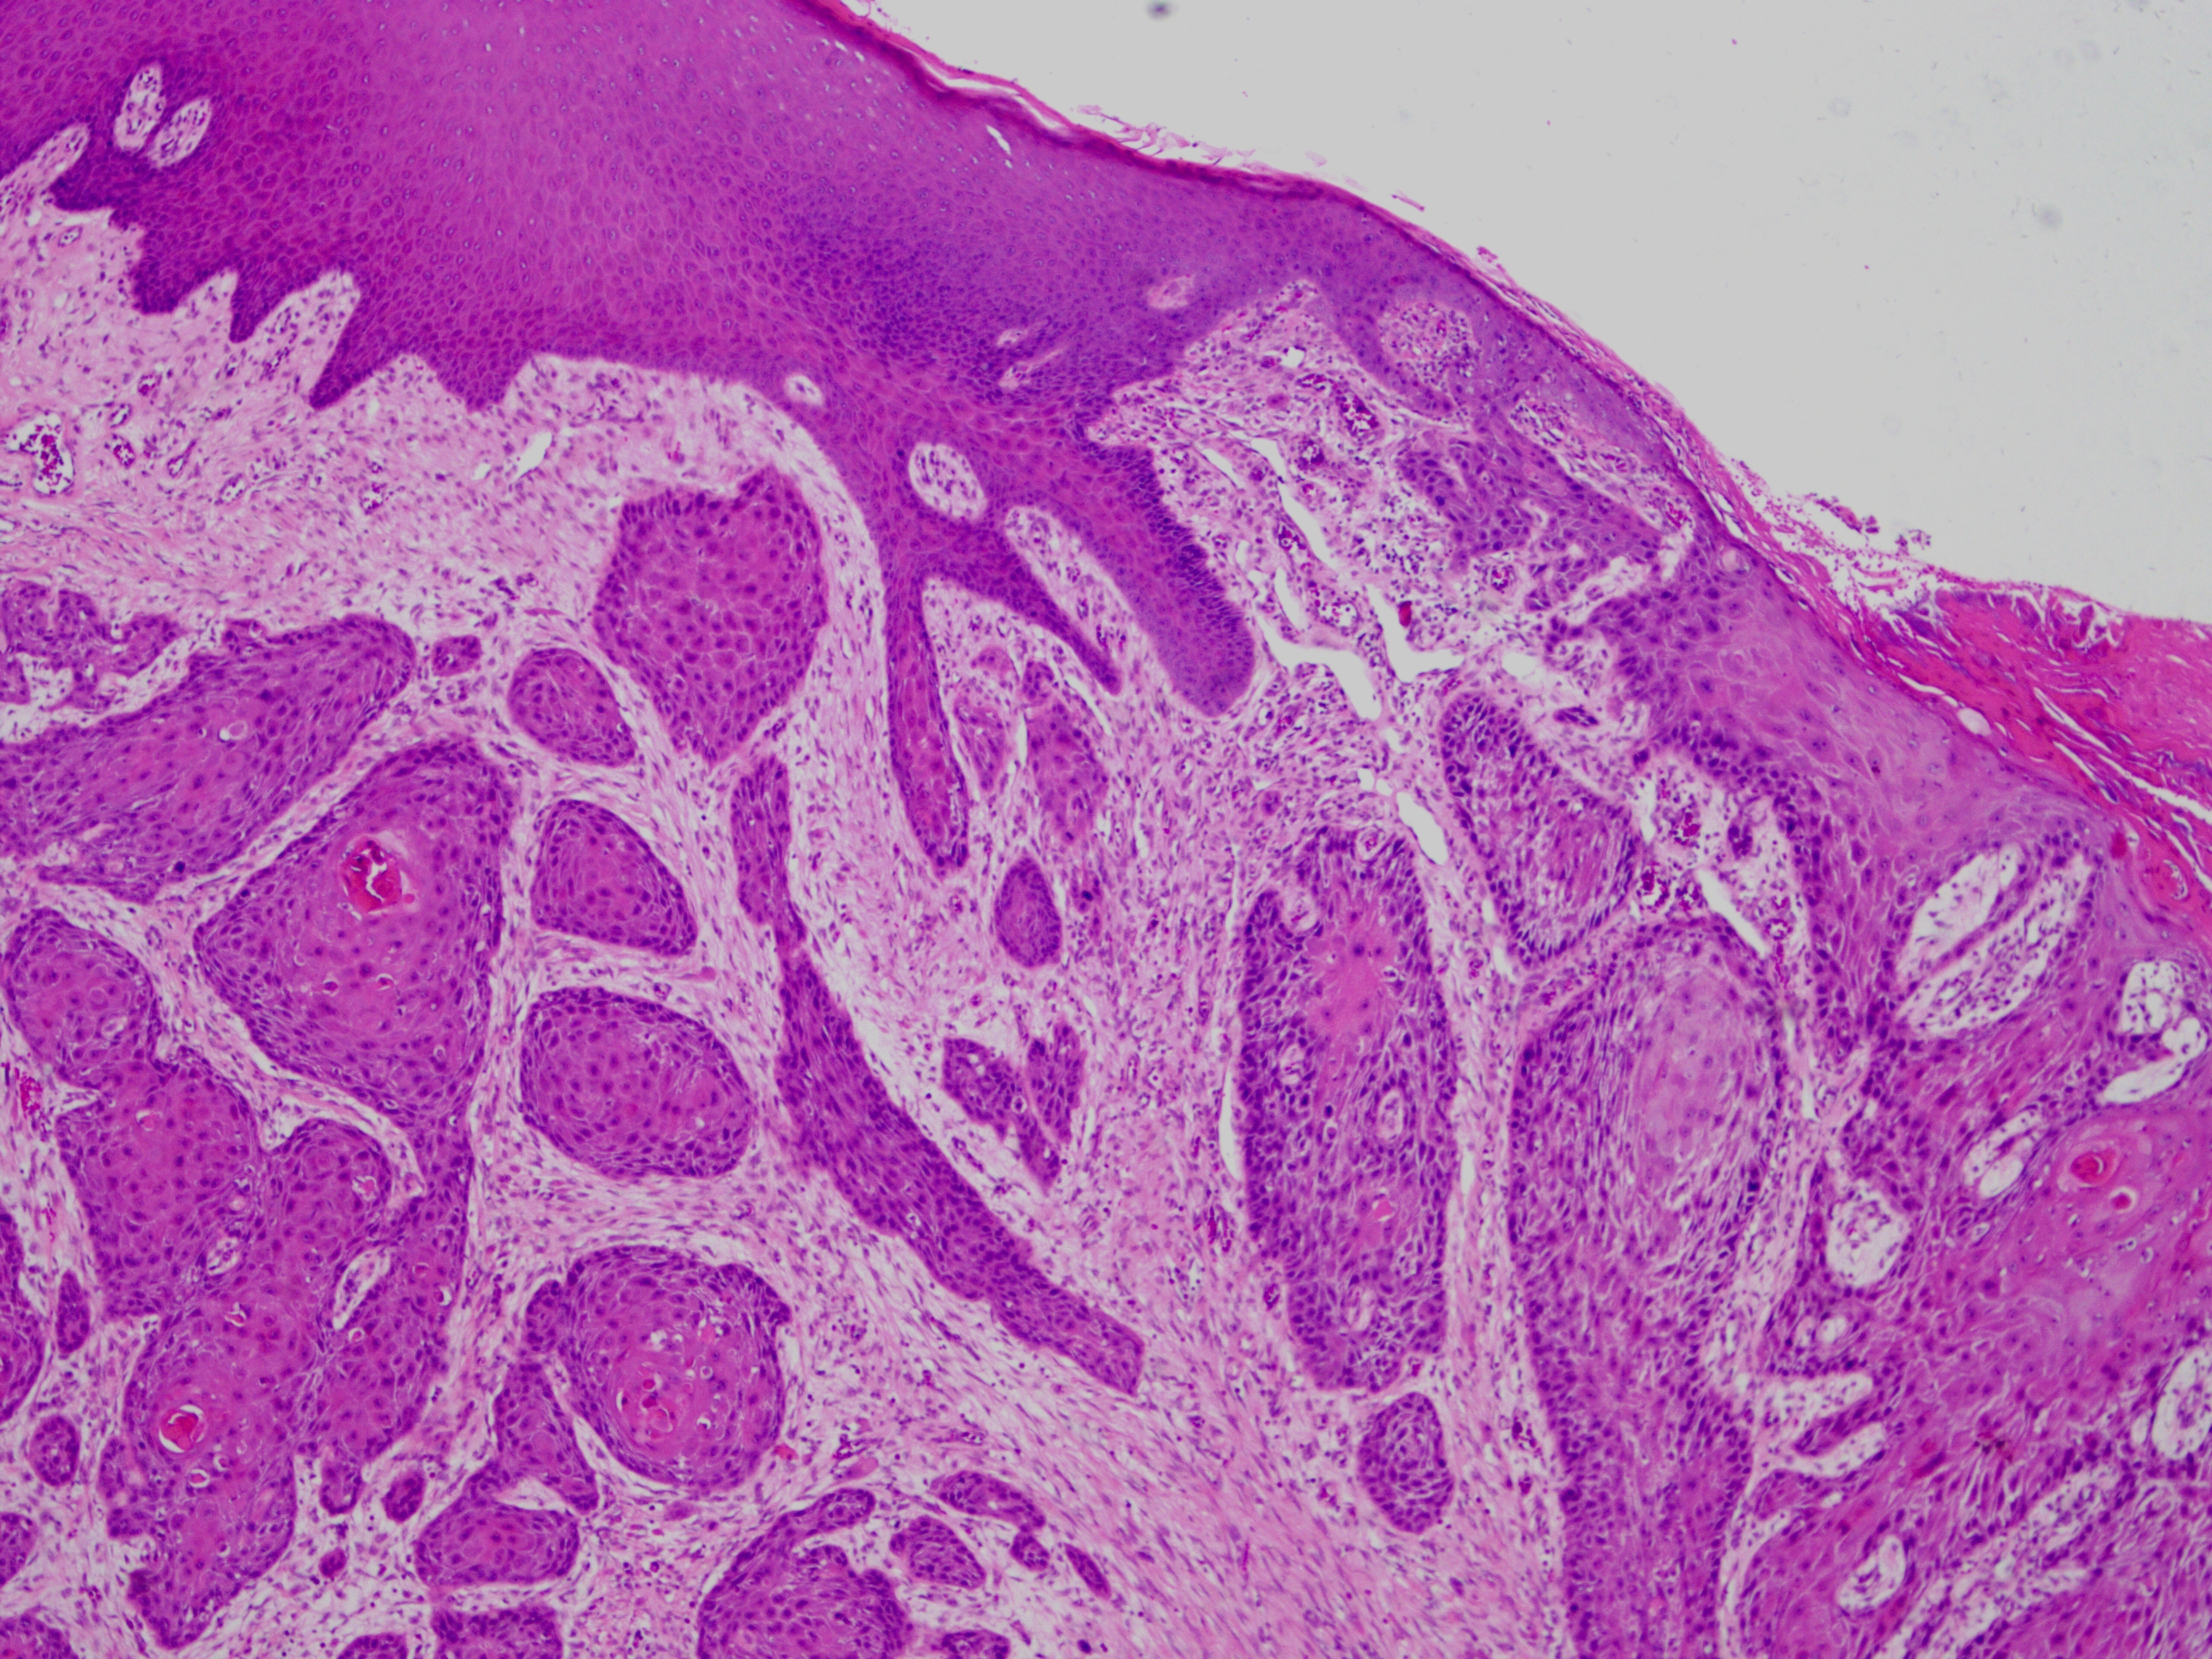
Image 1: H&E stain, 4× objective.
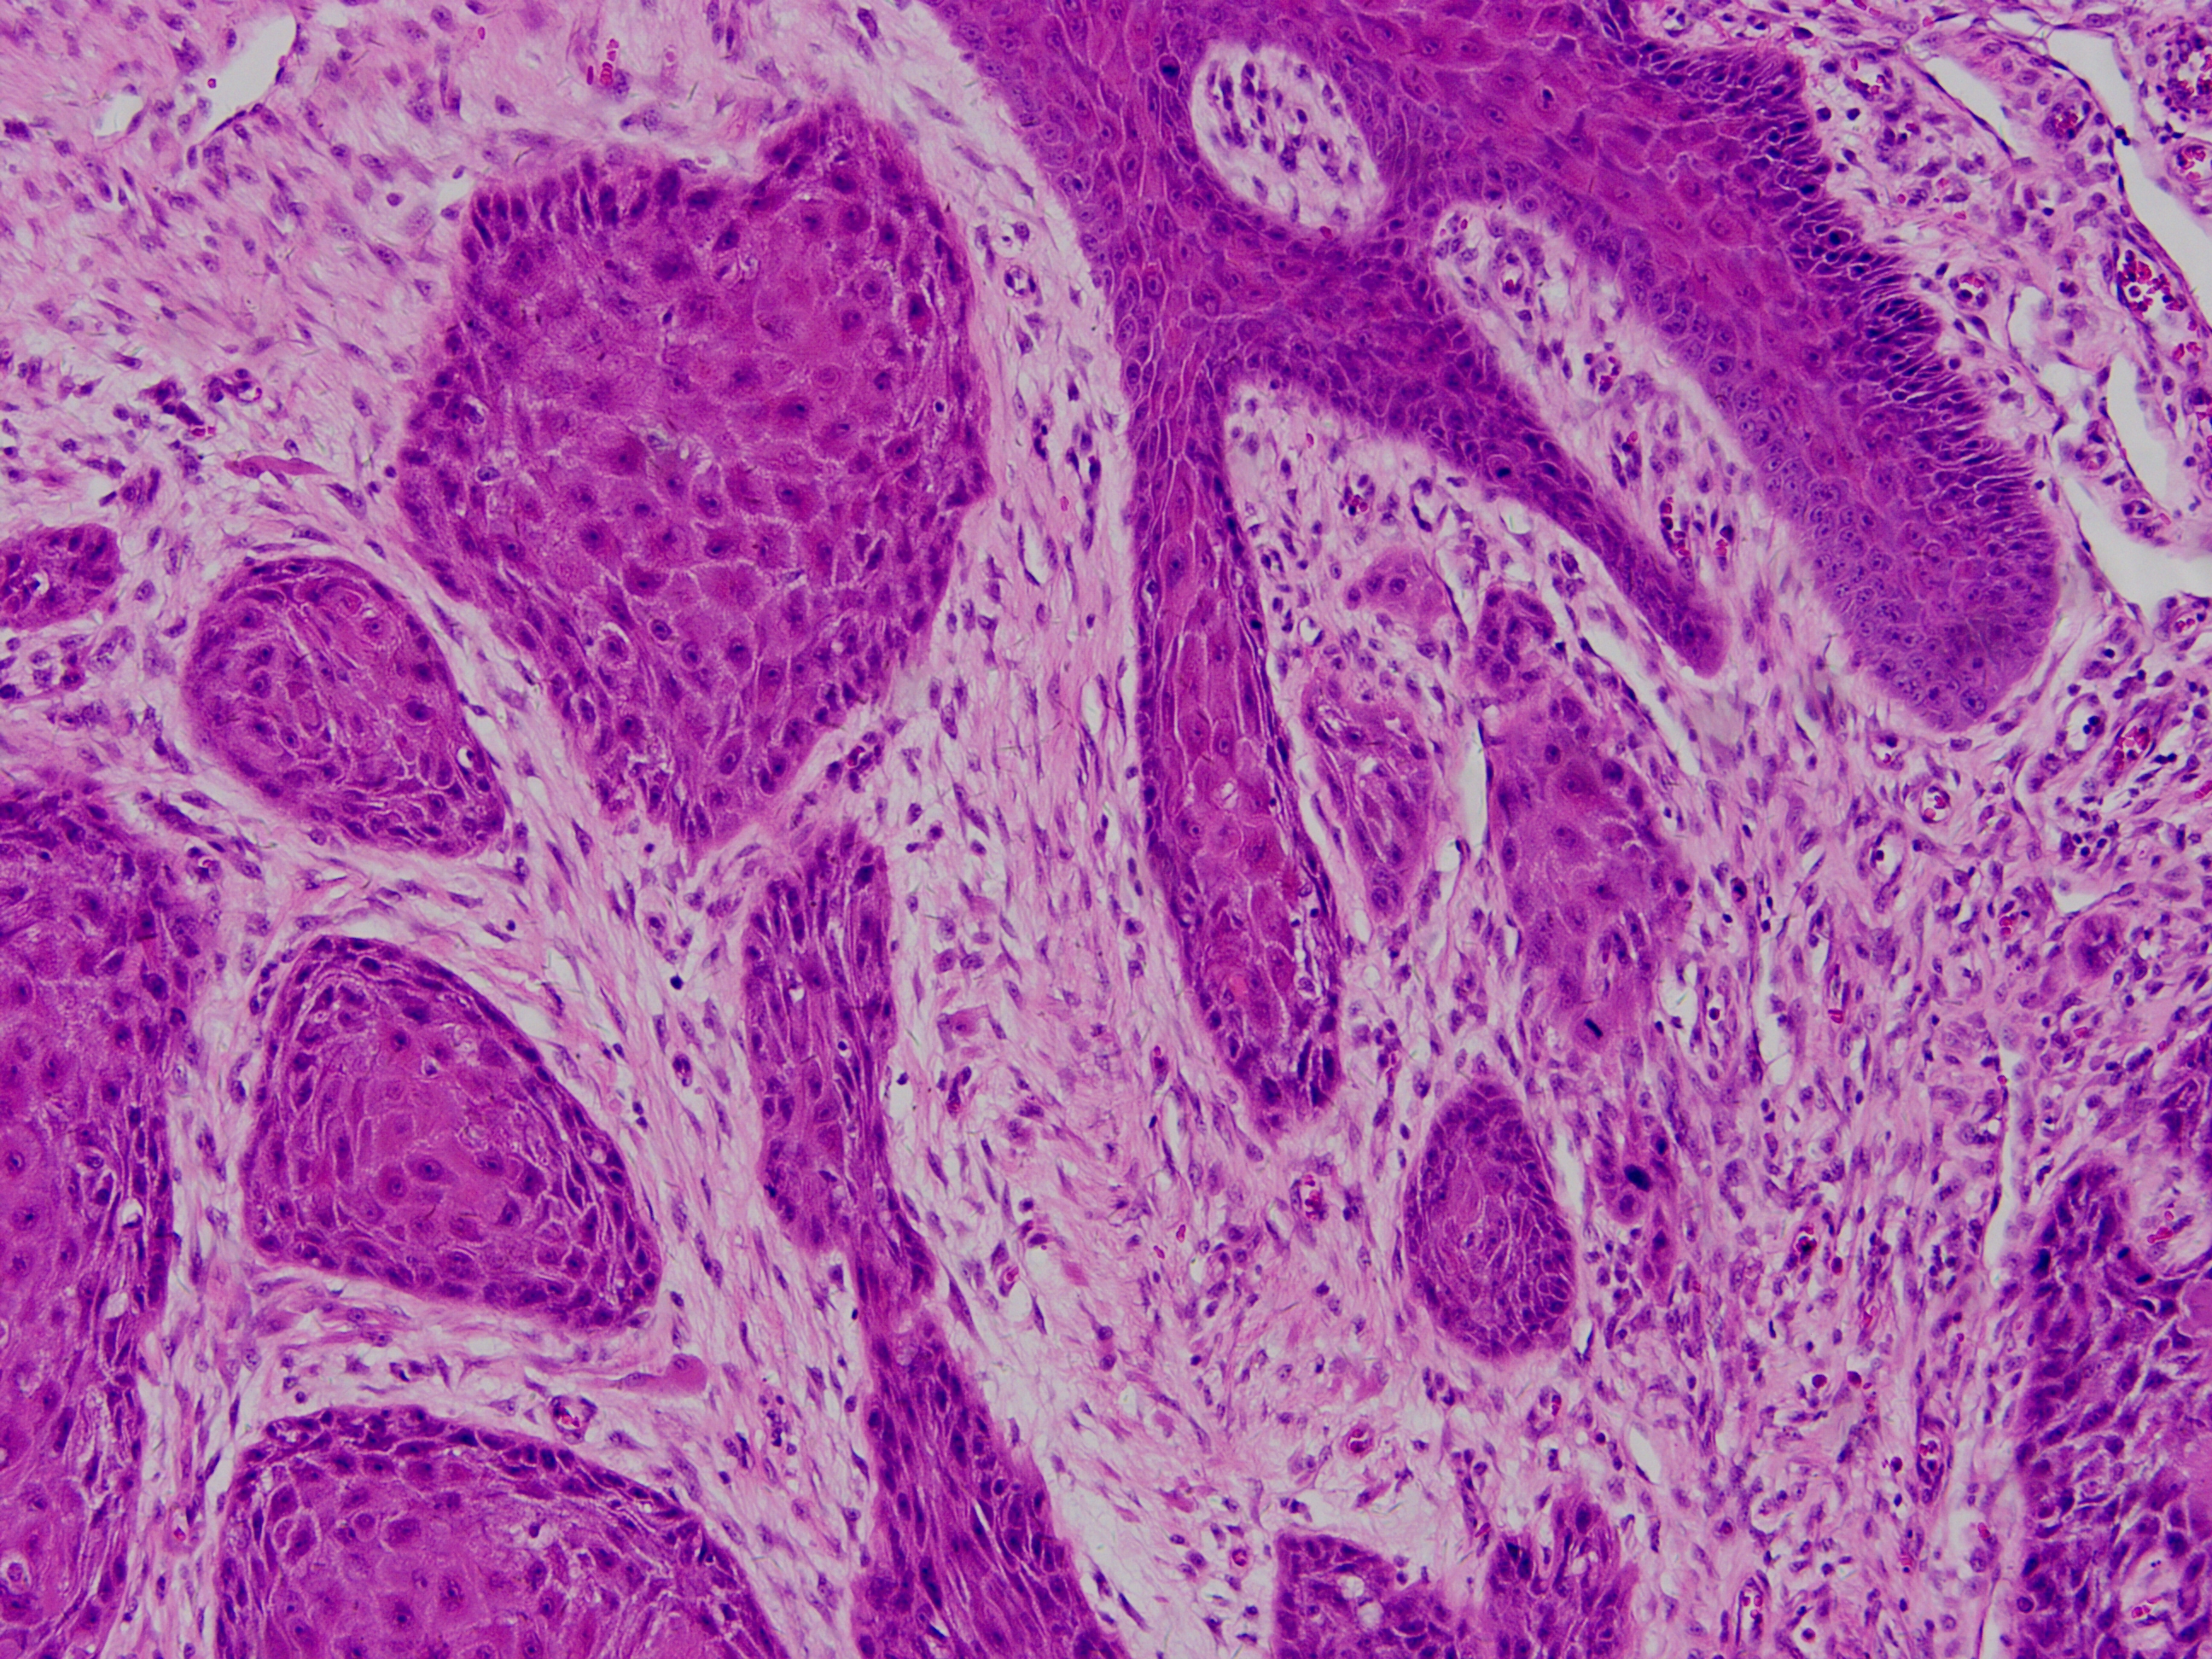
Image 2: H&E stain, 10× objective.
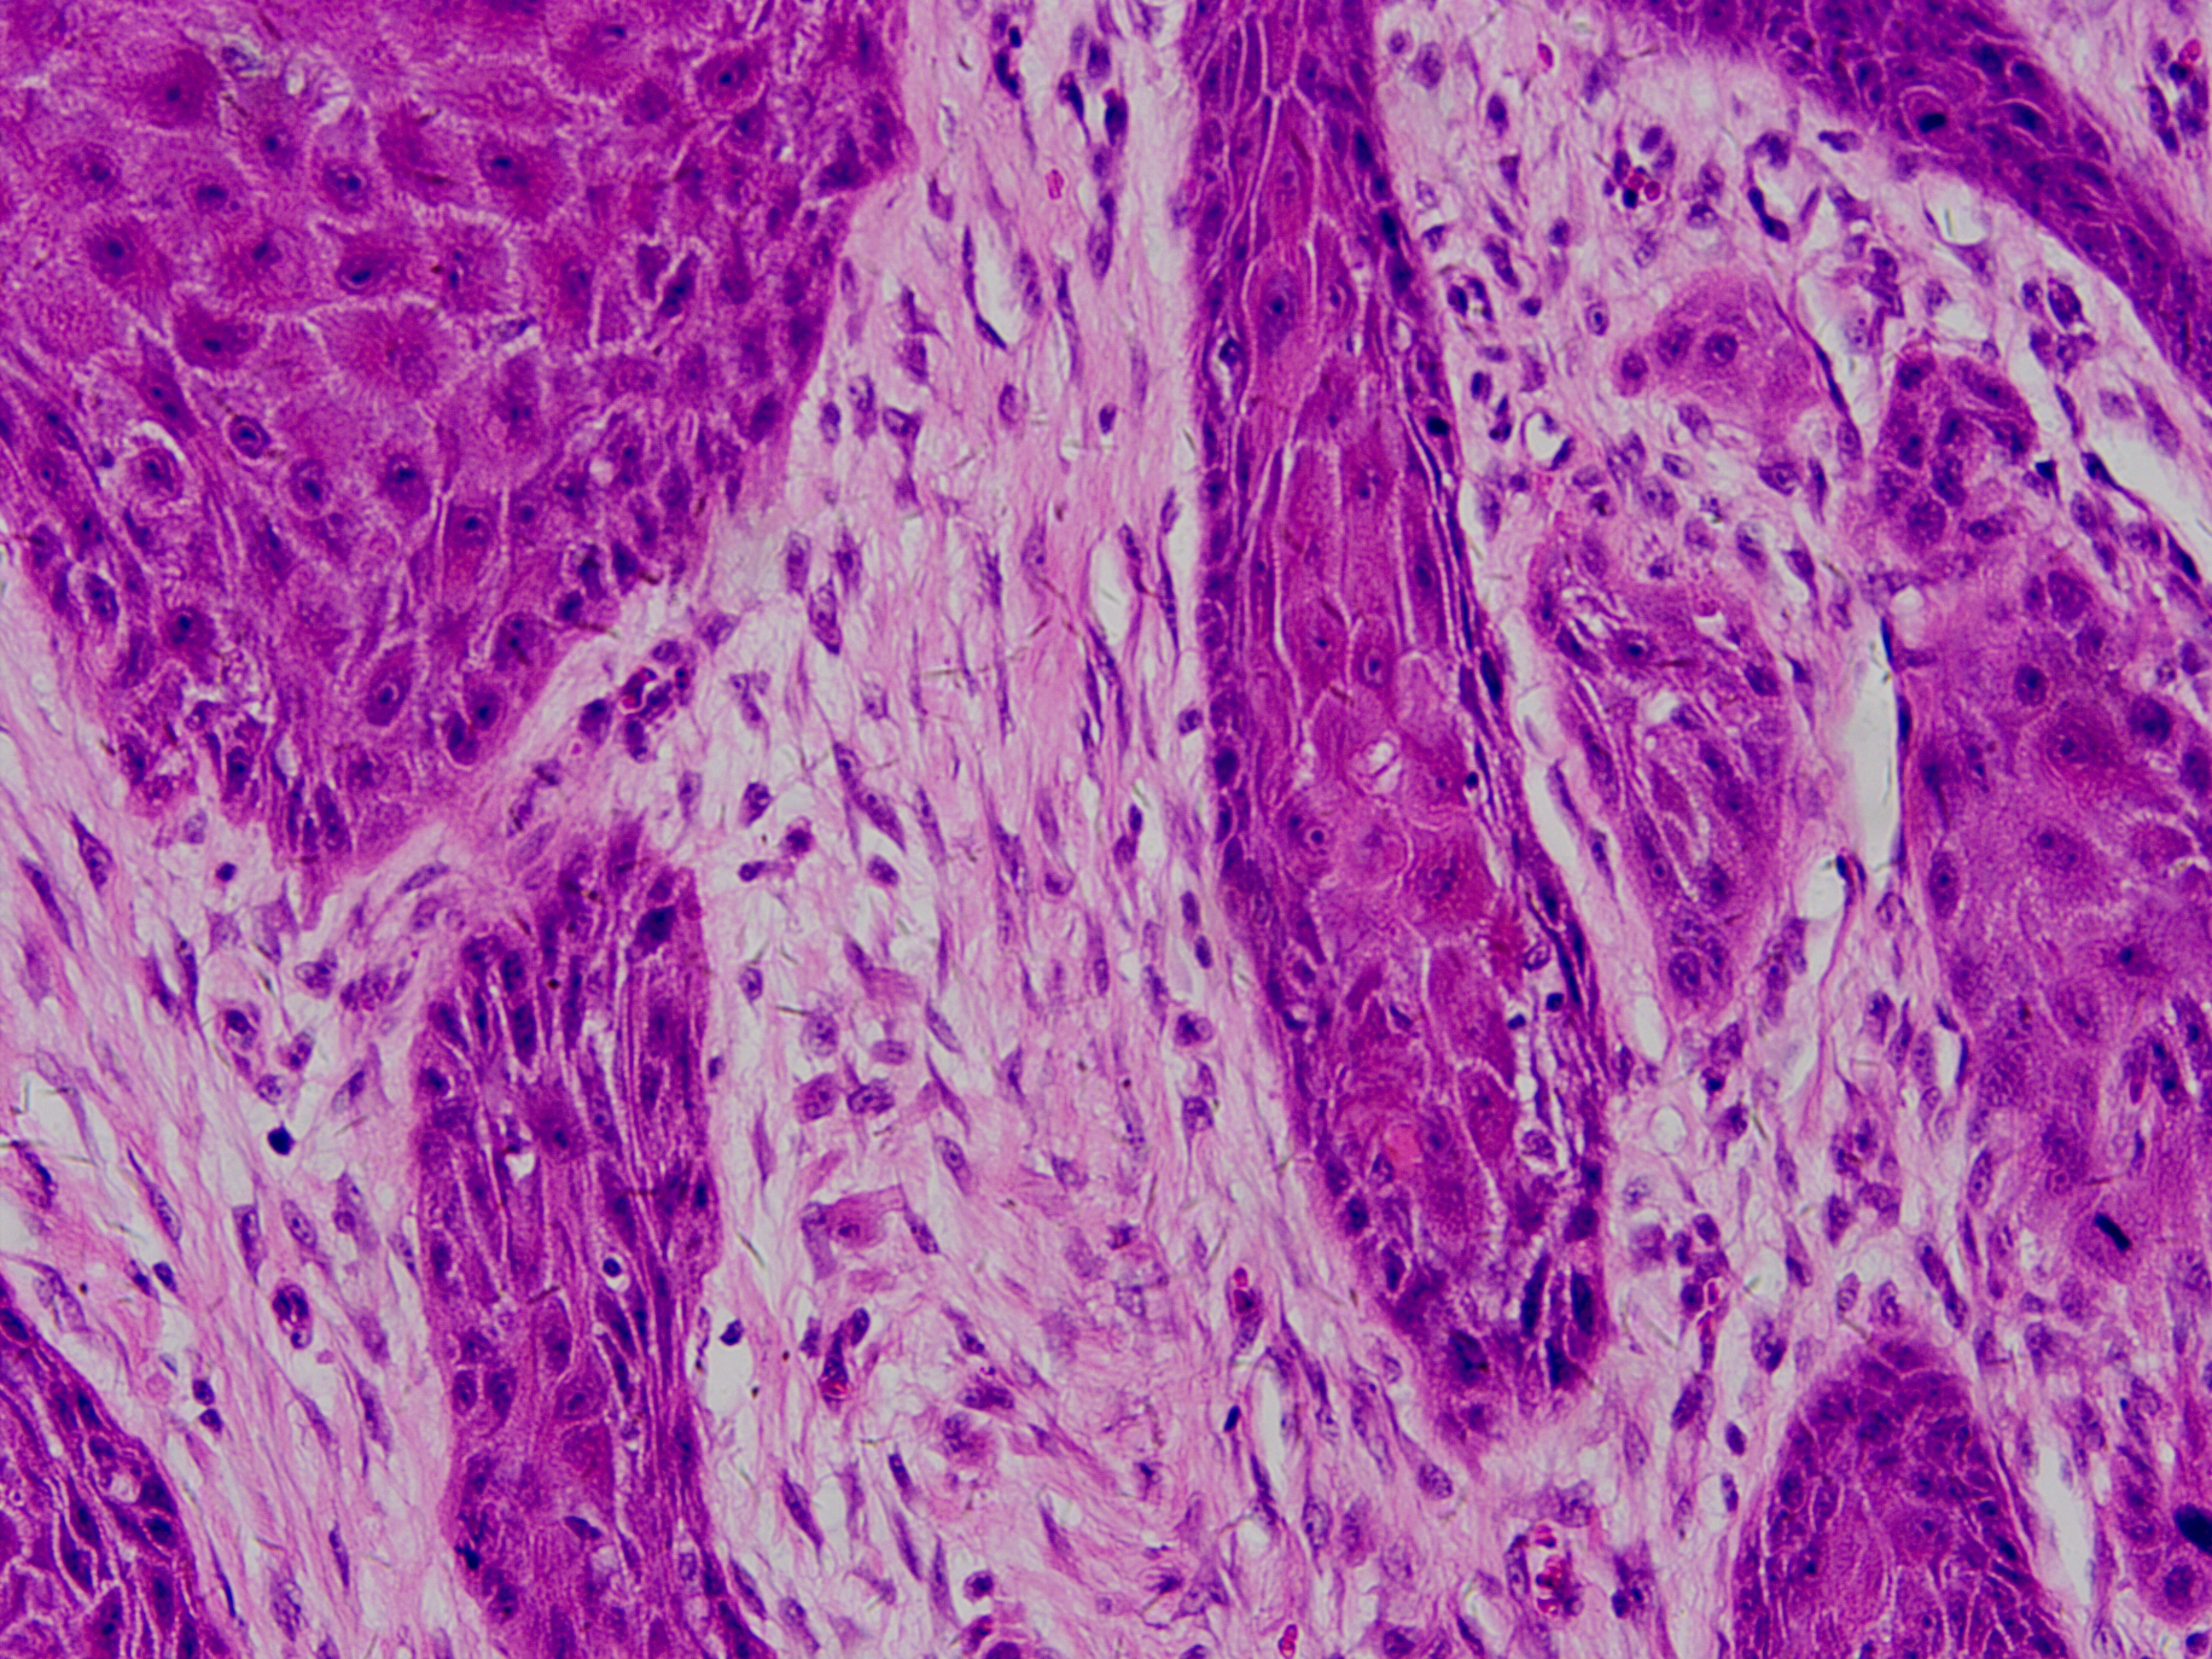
Image 3: H&E stain, 20× objective.
Formalin-fixed, paraffin-embedded tissue from the tongue, stained with H&E; three microscope photos from the lesion.
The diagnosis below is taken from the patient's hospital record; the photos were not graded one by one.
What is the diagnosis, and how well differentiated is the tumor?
Squamous cell carcinoma, moderately differentiated.